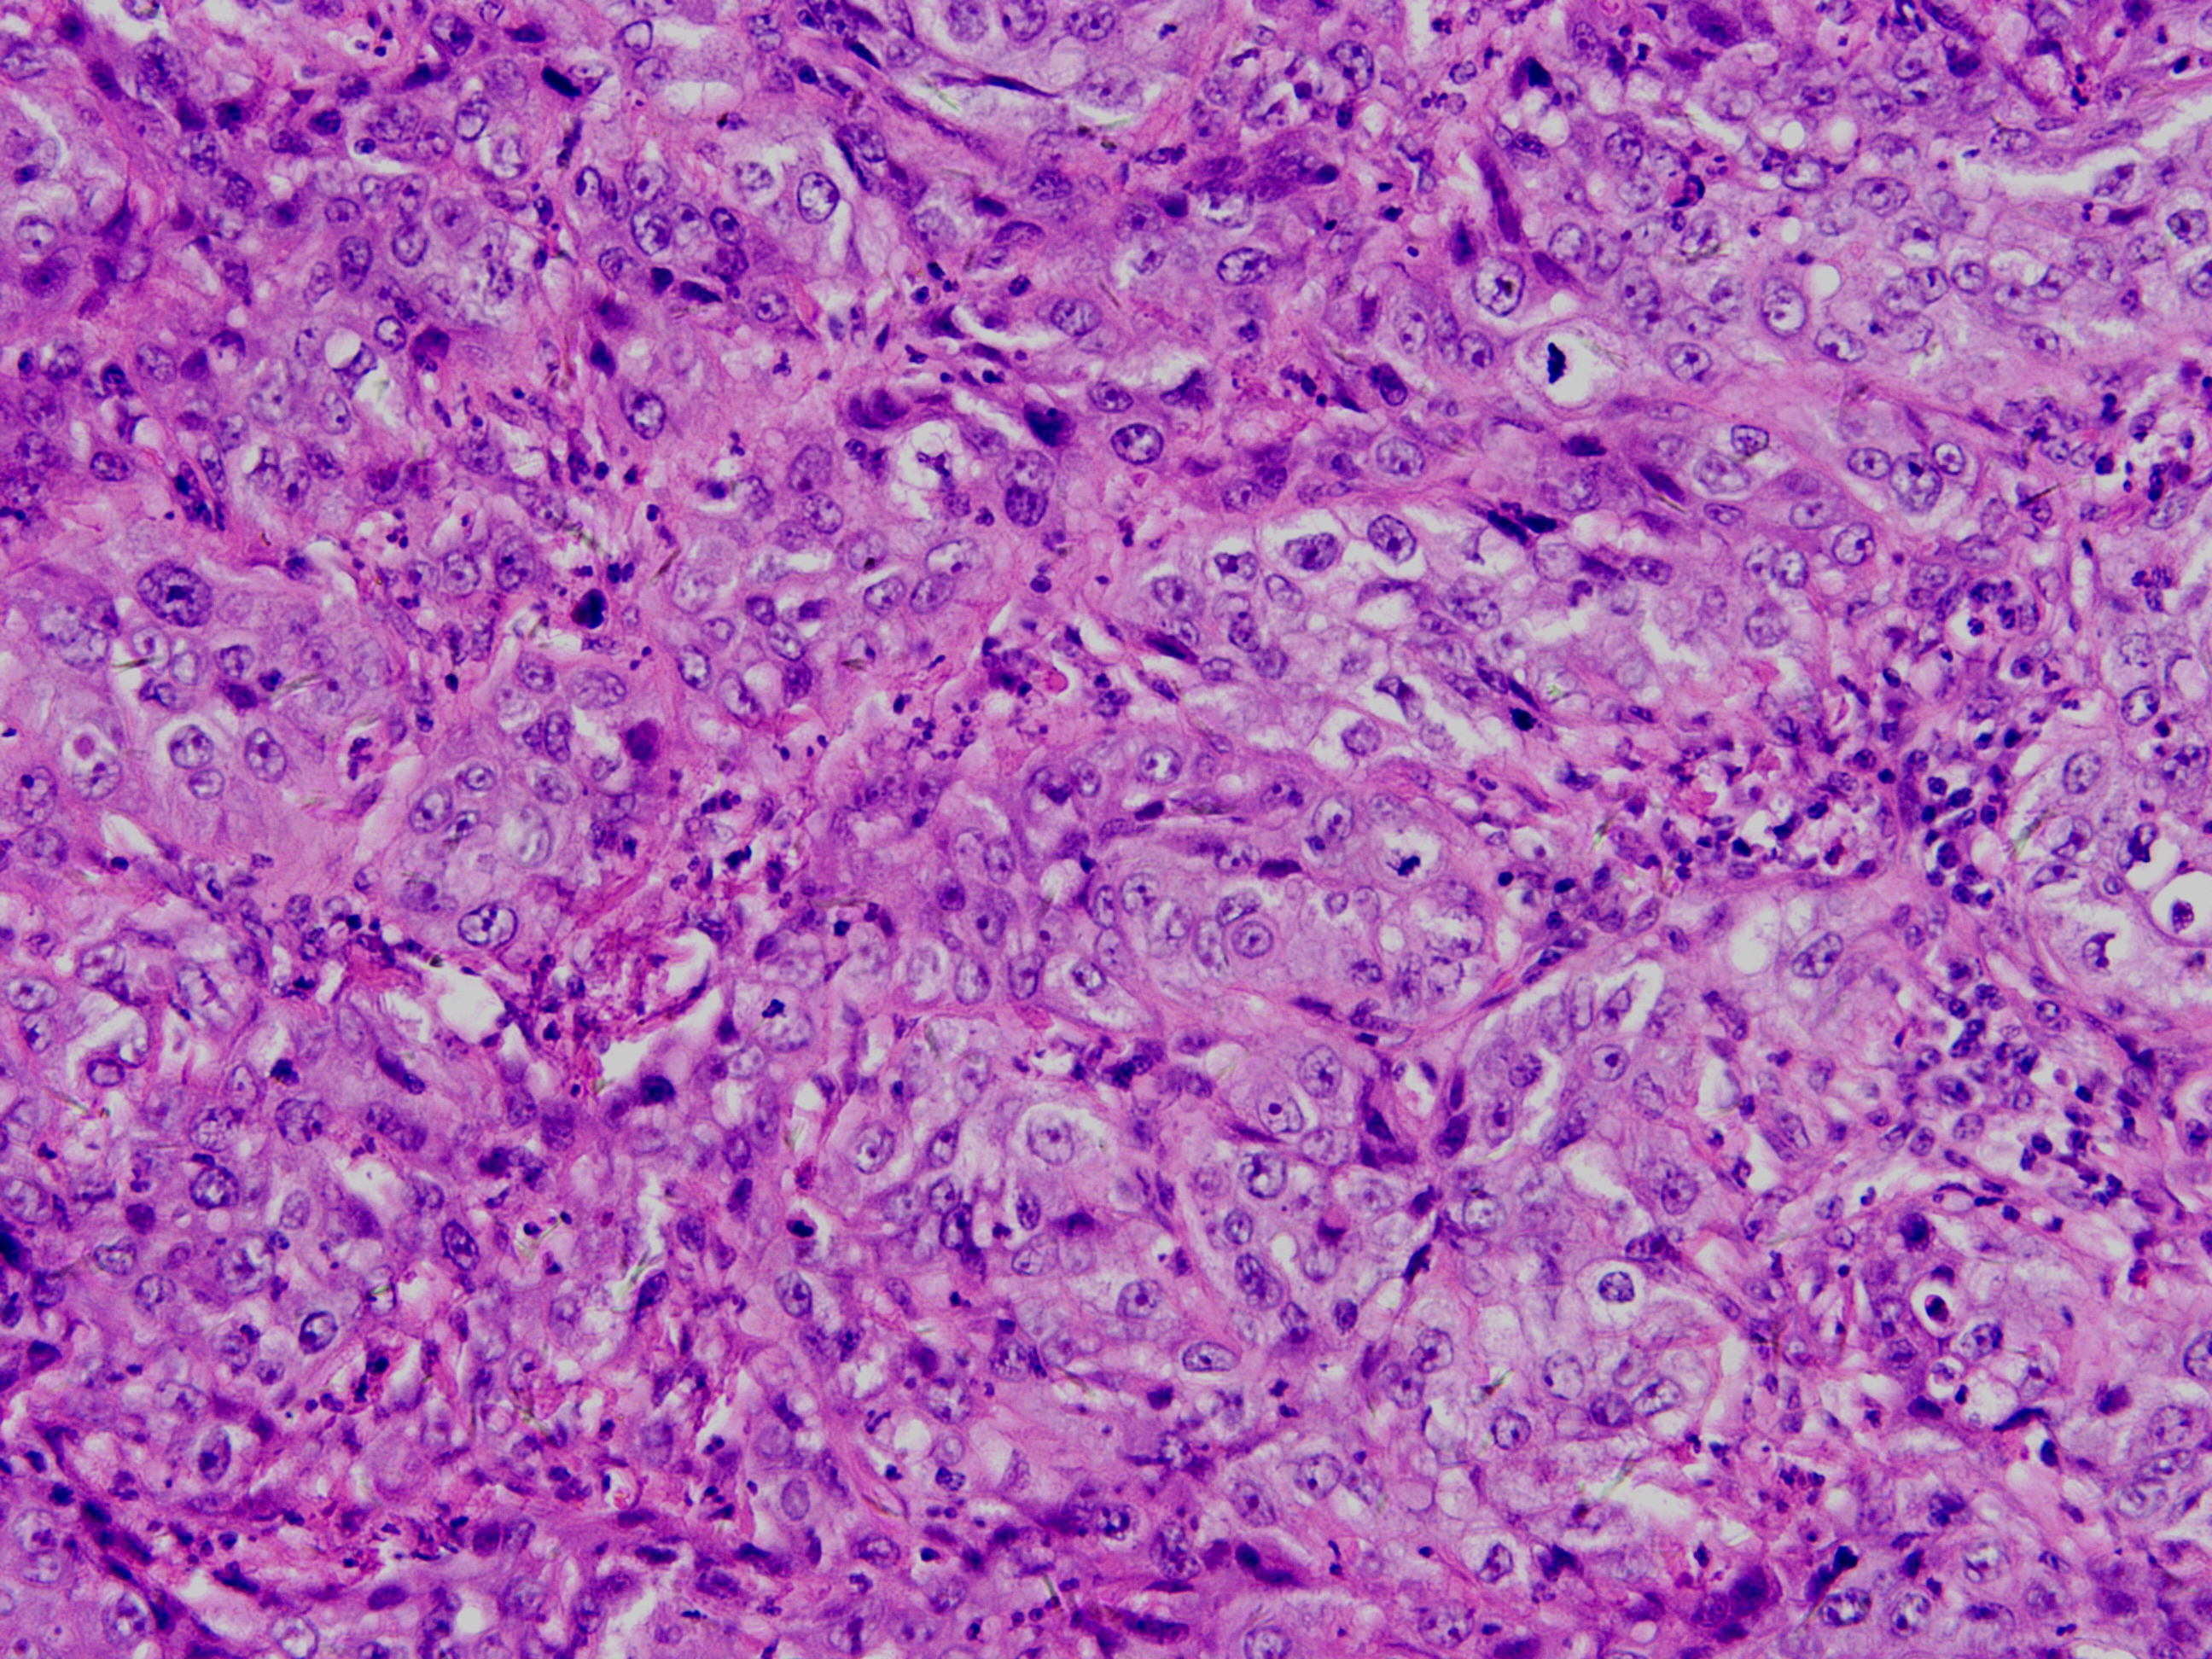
View 1: 20x objective.
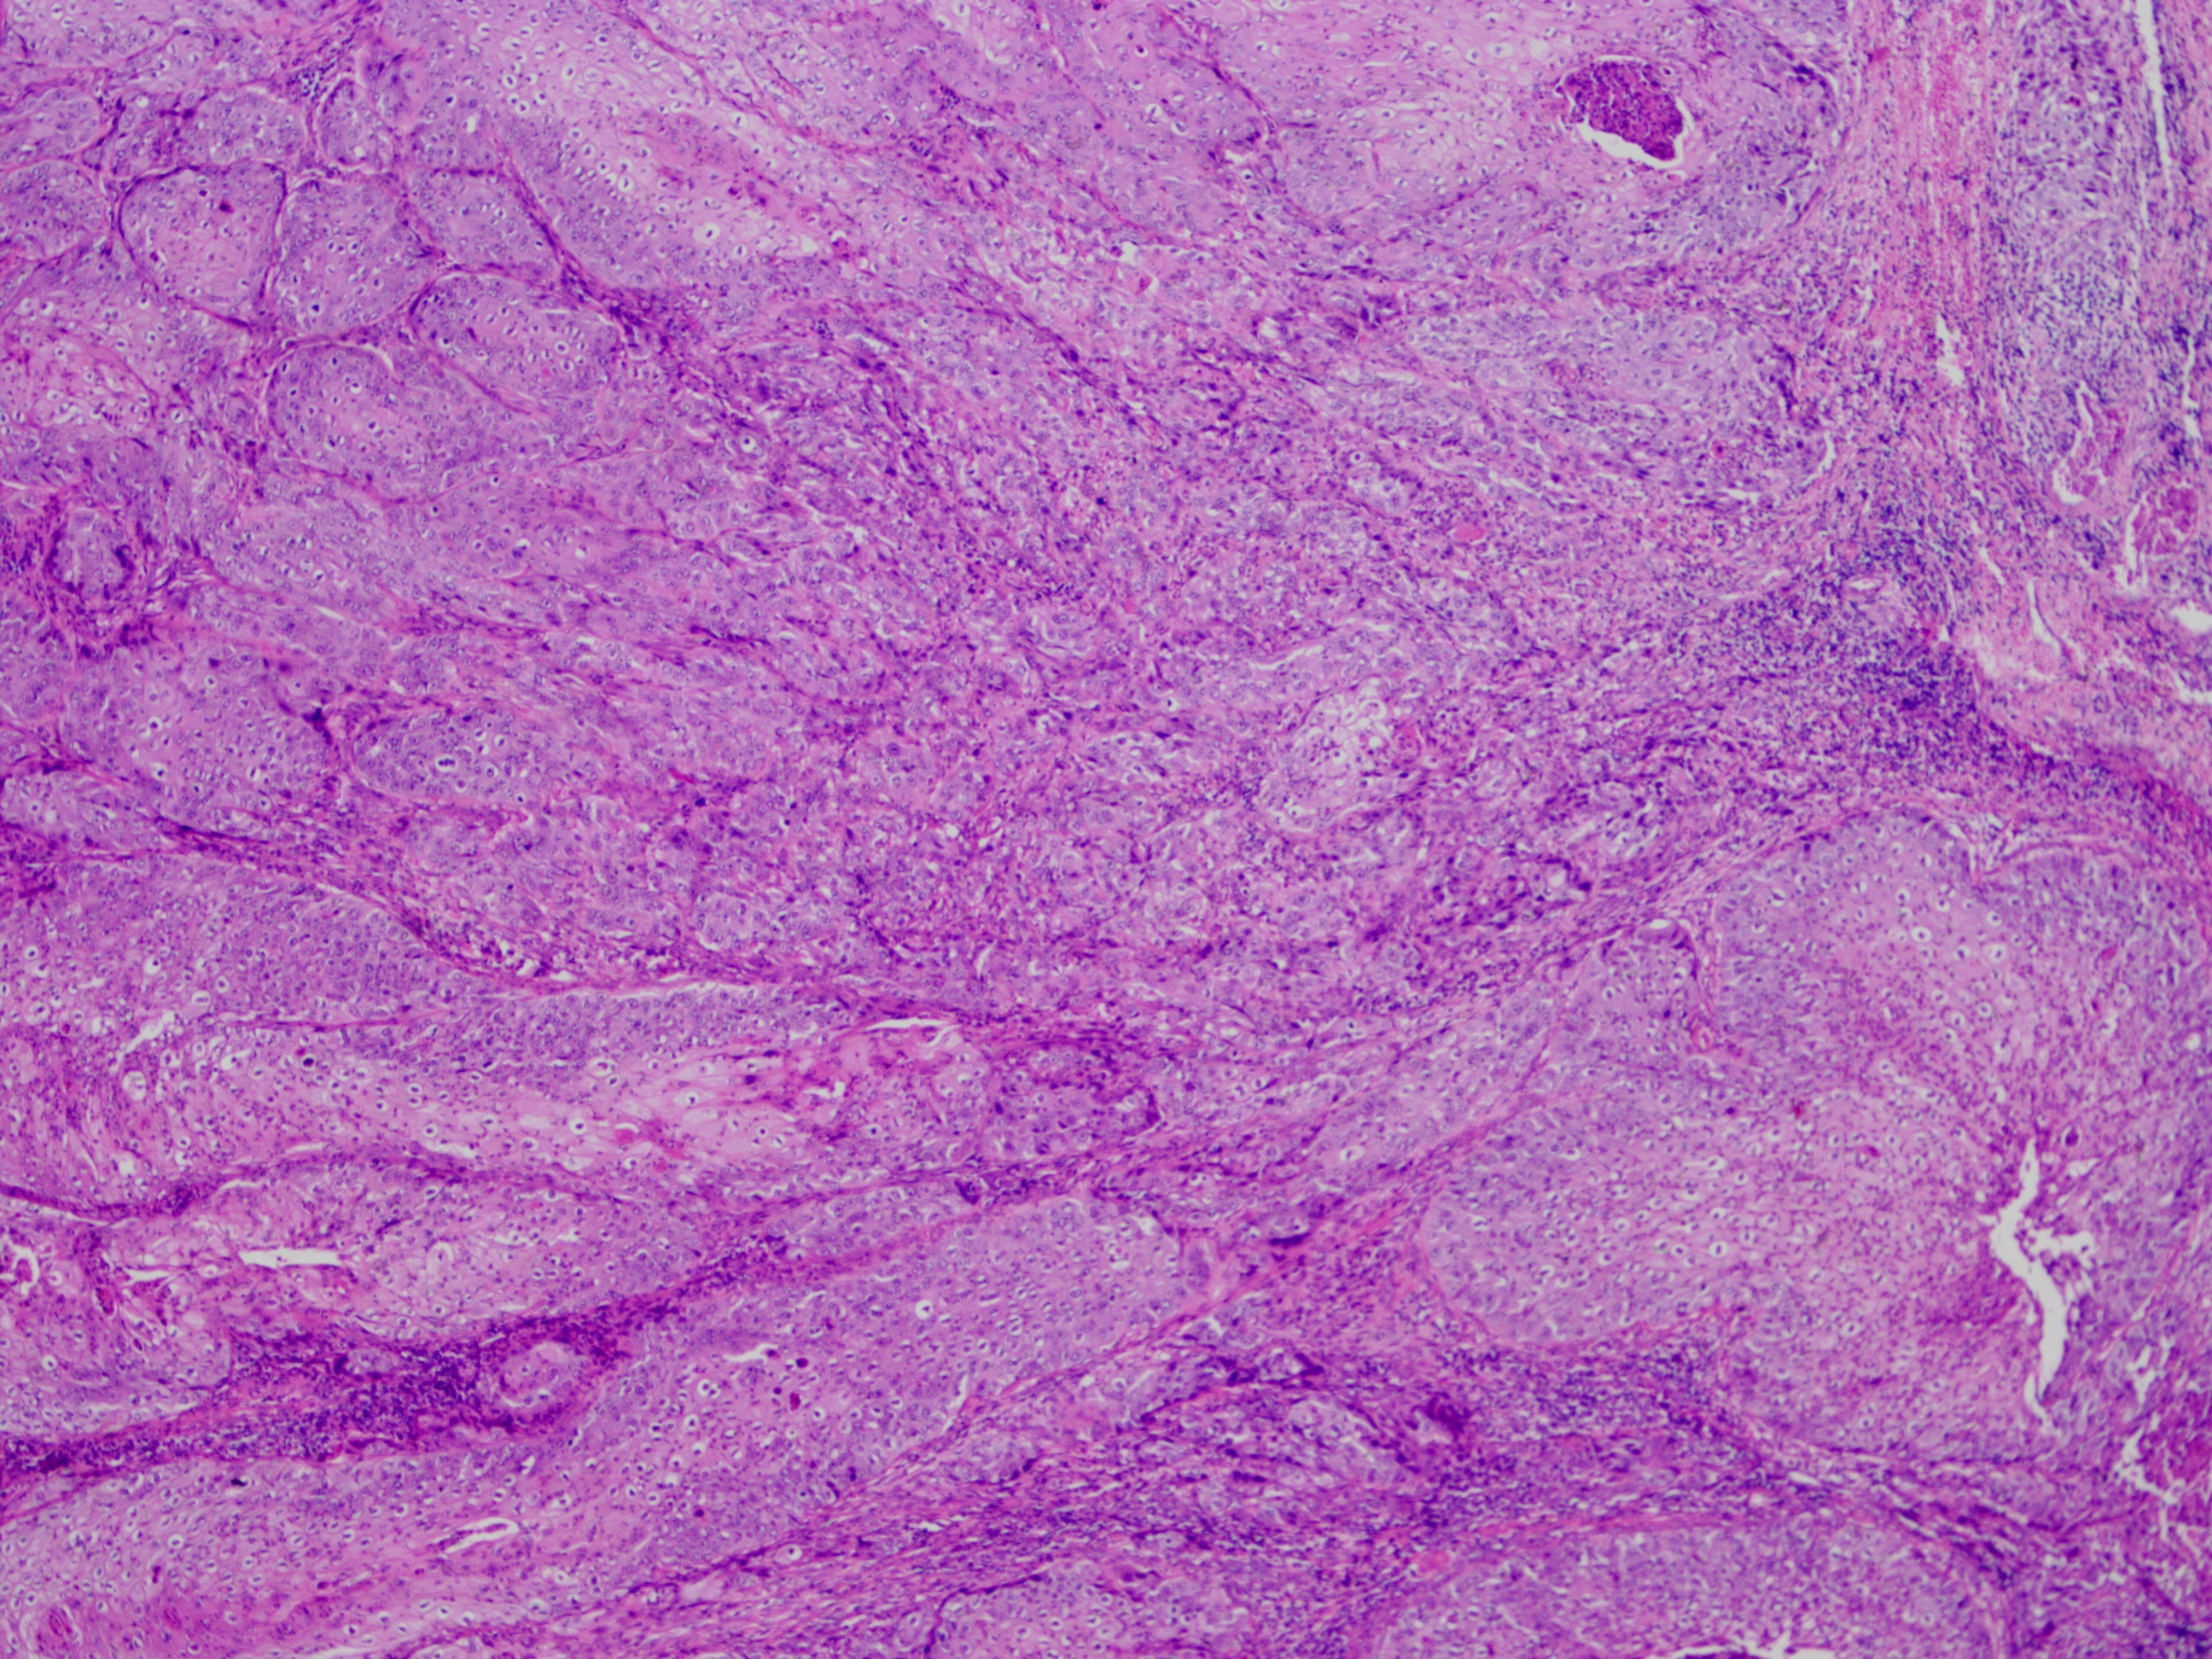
View 2: 4x objective.
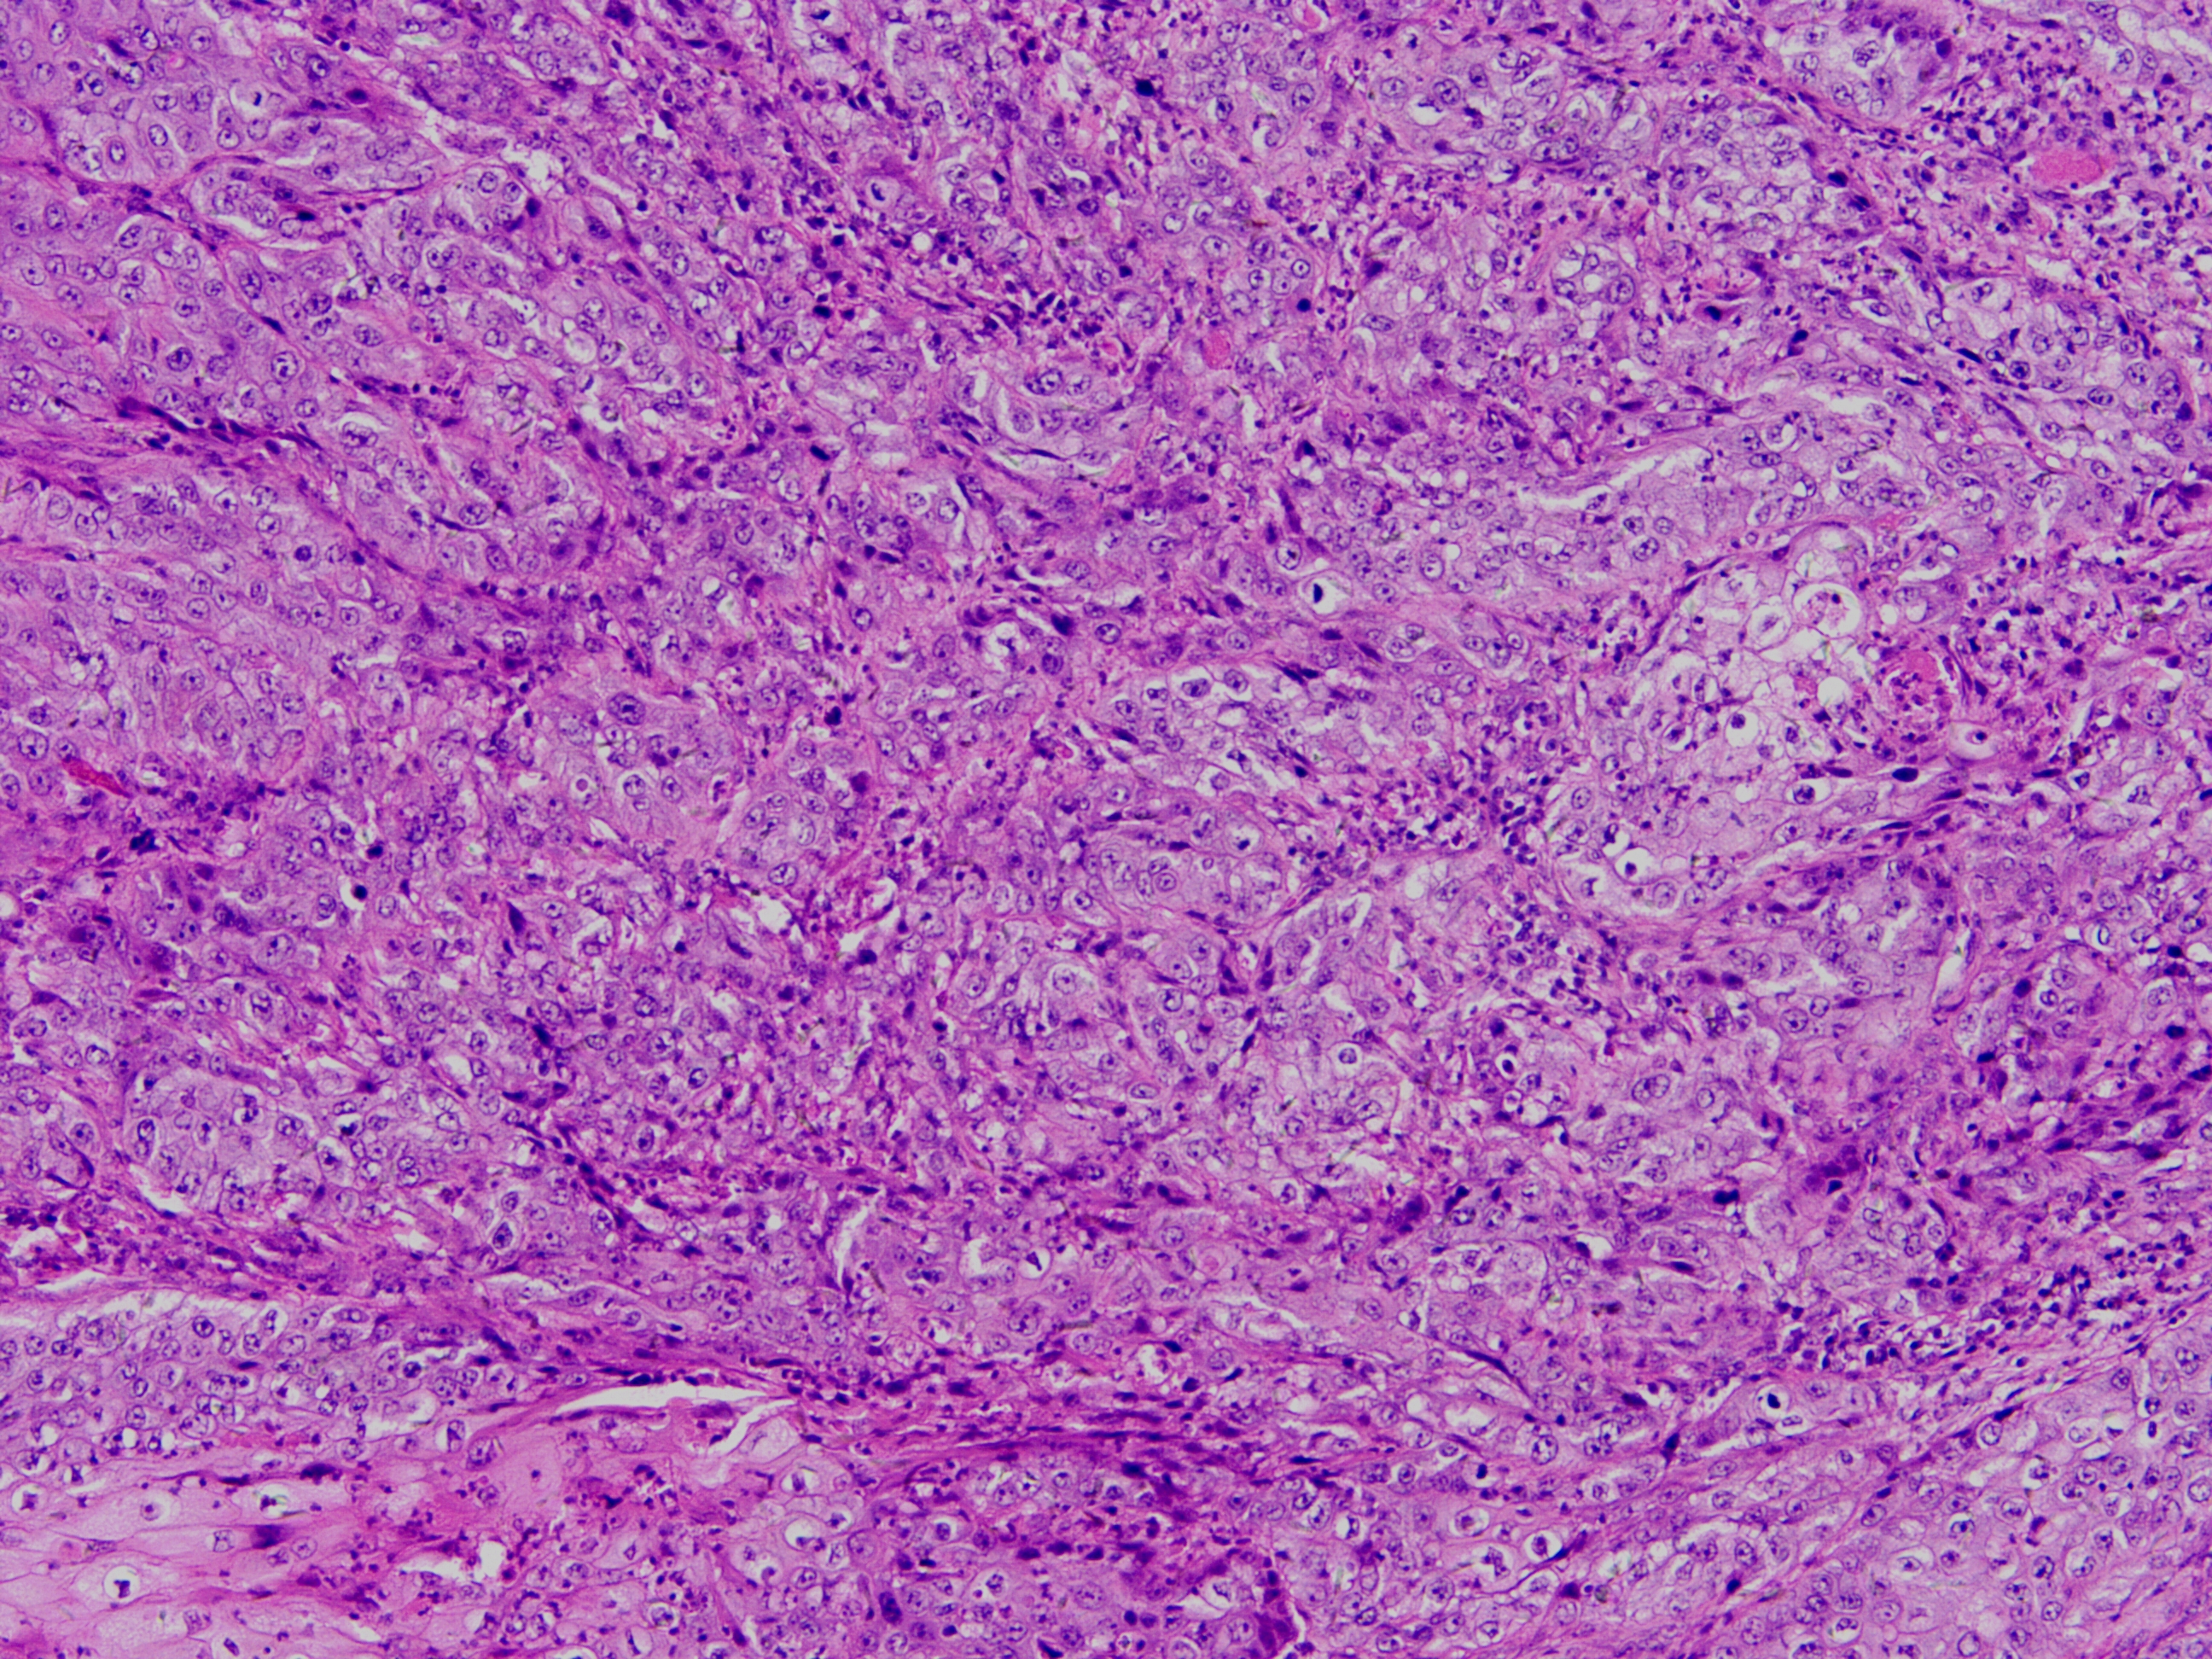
View 3: 10x objective.
Paraffin section from the oropharynx or palate, H&E: three views of one area from the central part of the tumor.
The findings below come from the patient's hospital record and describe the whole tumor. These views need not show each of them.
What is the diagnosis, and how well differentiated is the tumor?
Moderately differentiated squamous cell carcinoma of the oropharynx or palate.
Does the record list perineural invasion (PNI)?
No.
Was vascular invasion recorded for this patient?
No.
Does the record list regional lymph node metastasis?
Yes.
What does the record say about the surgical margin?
Clear of tumor.